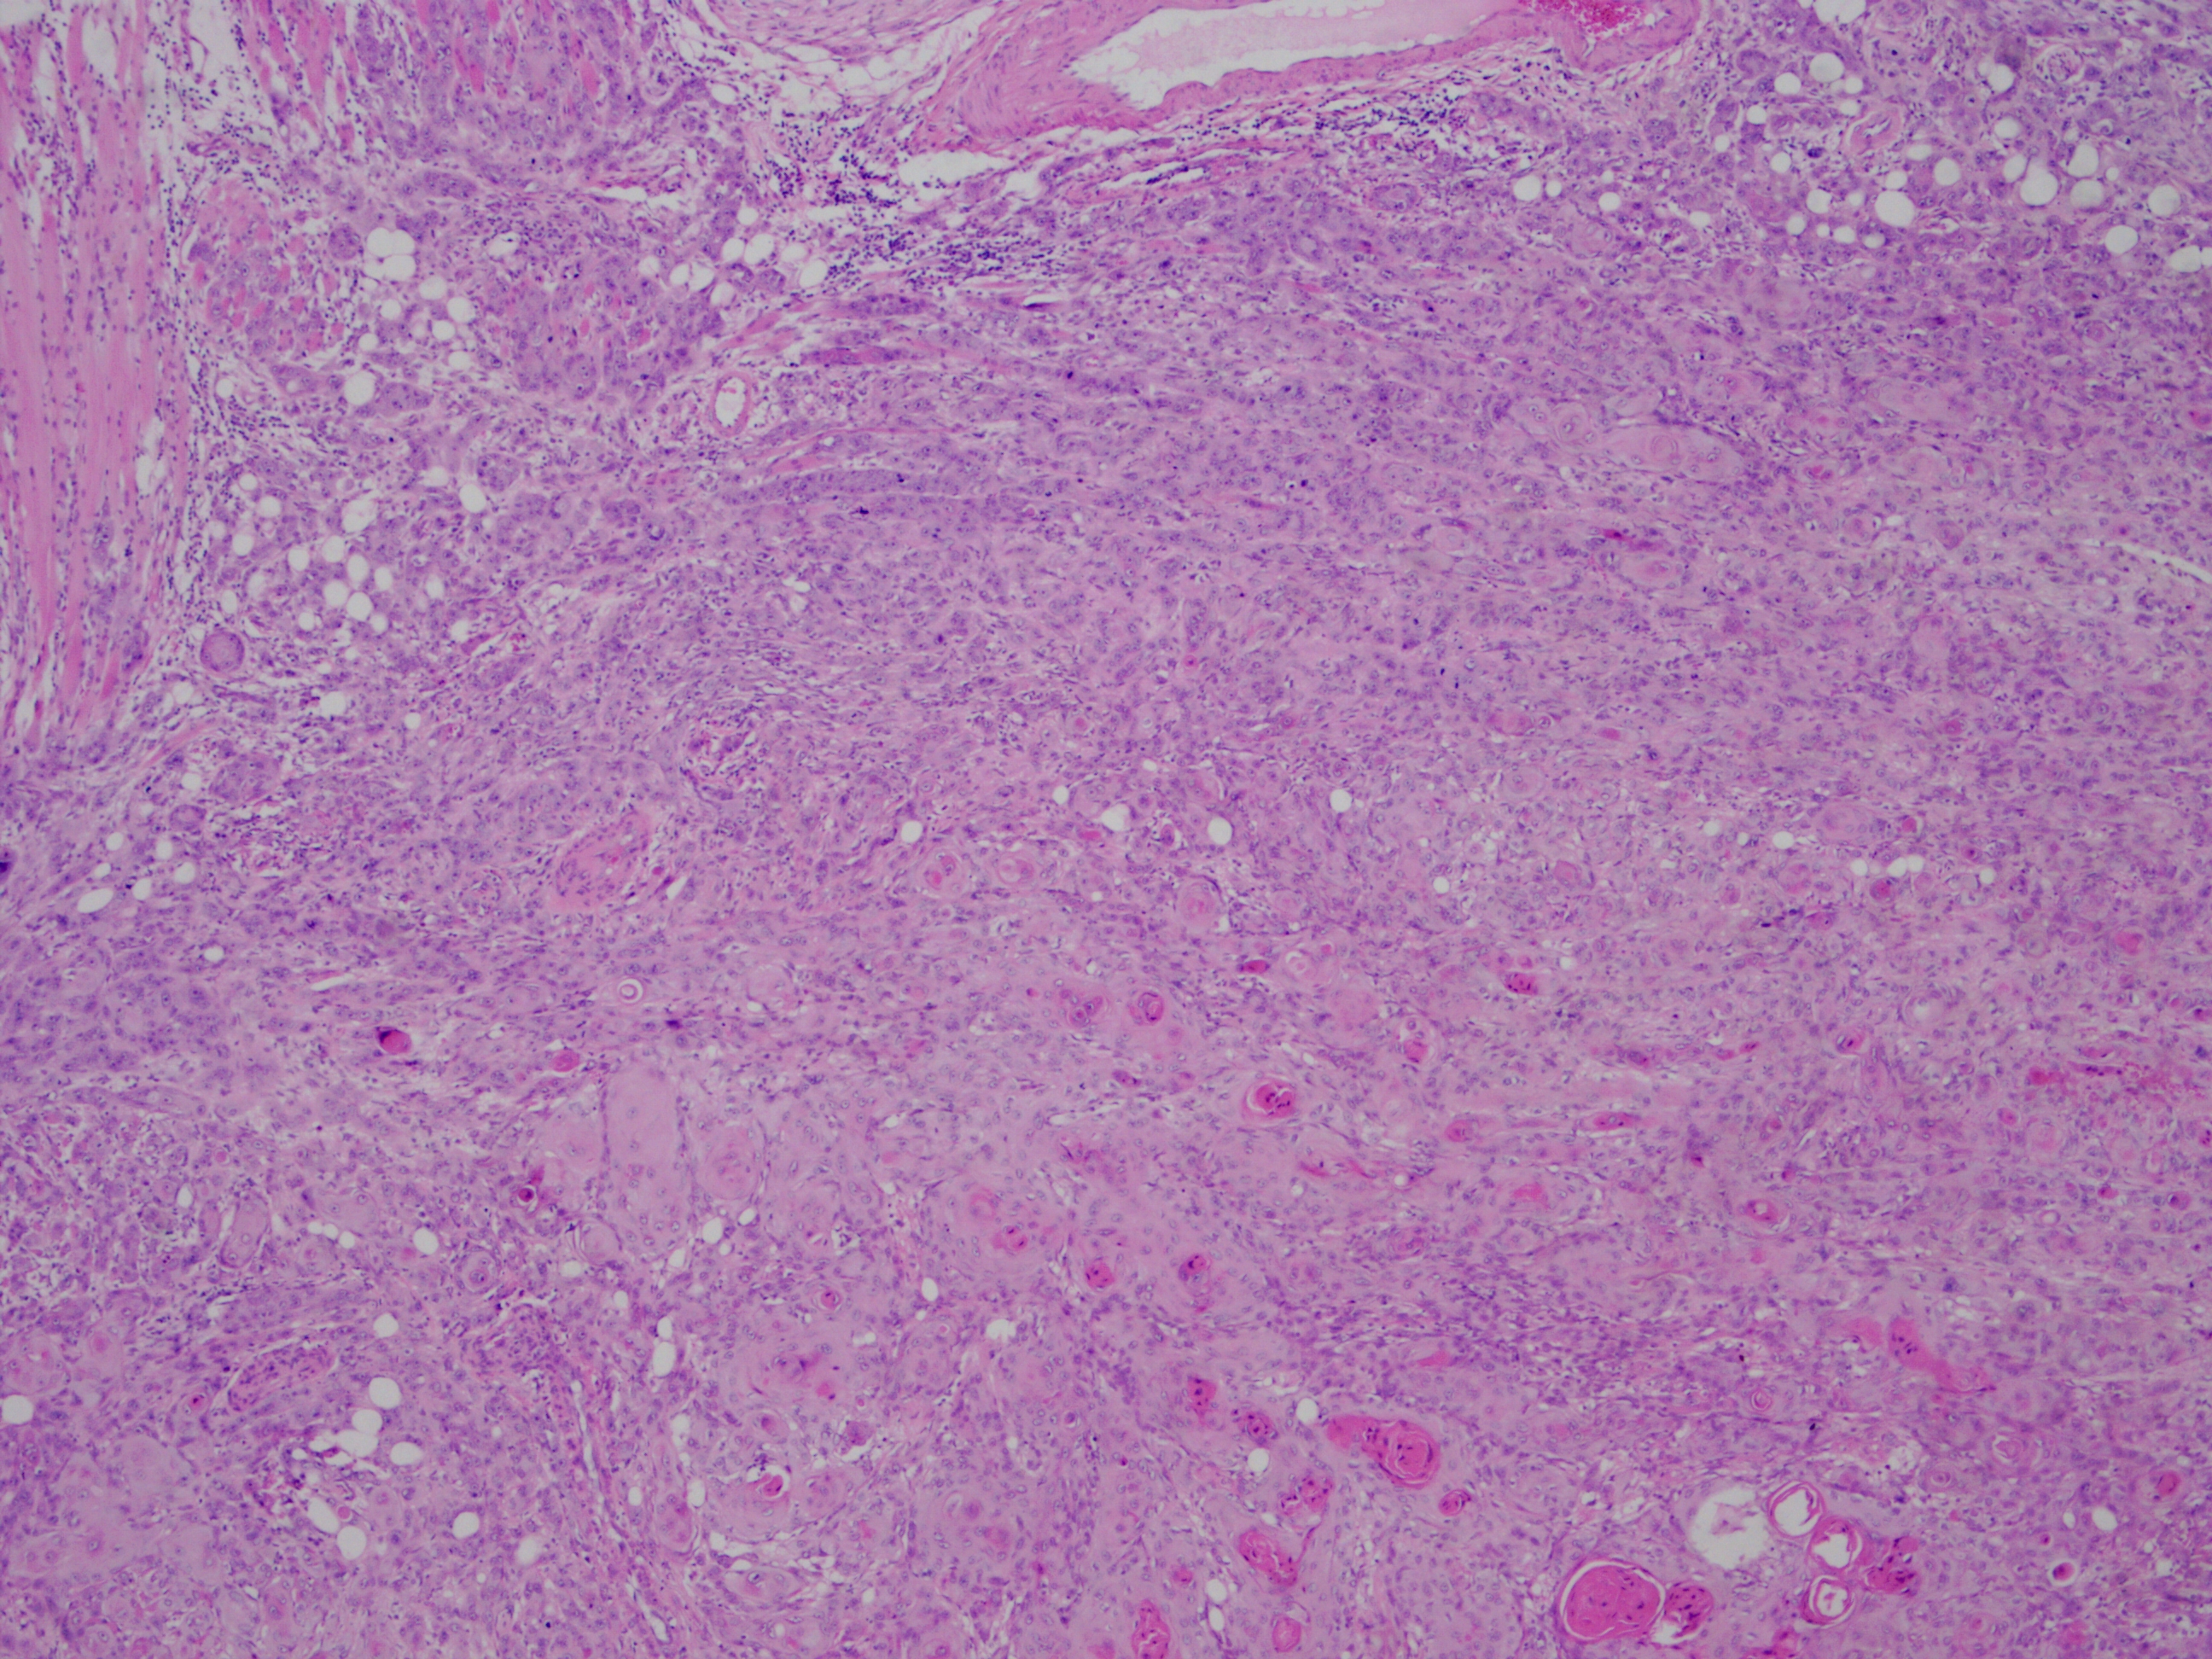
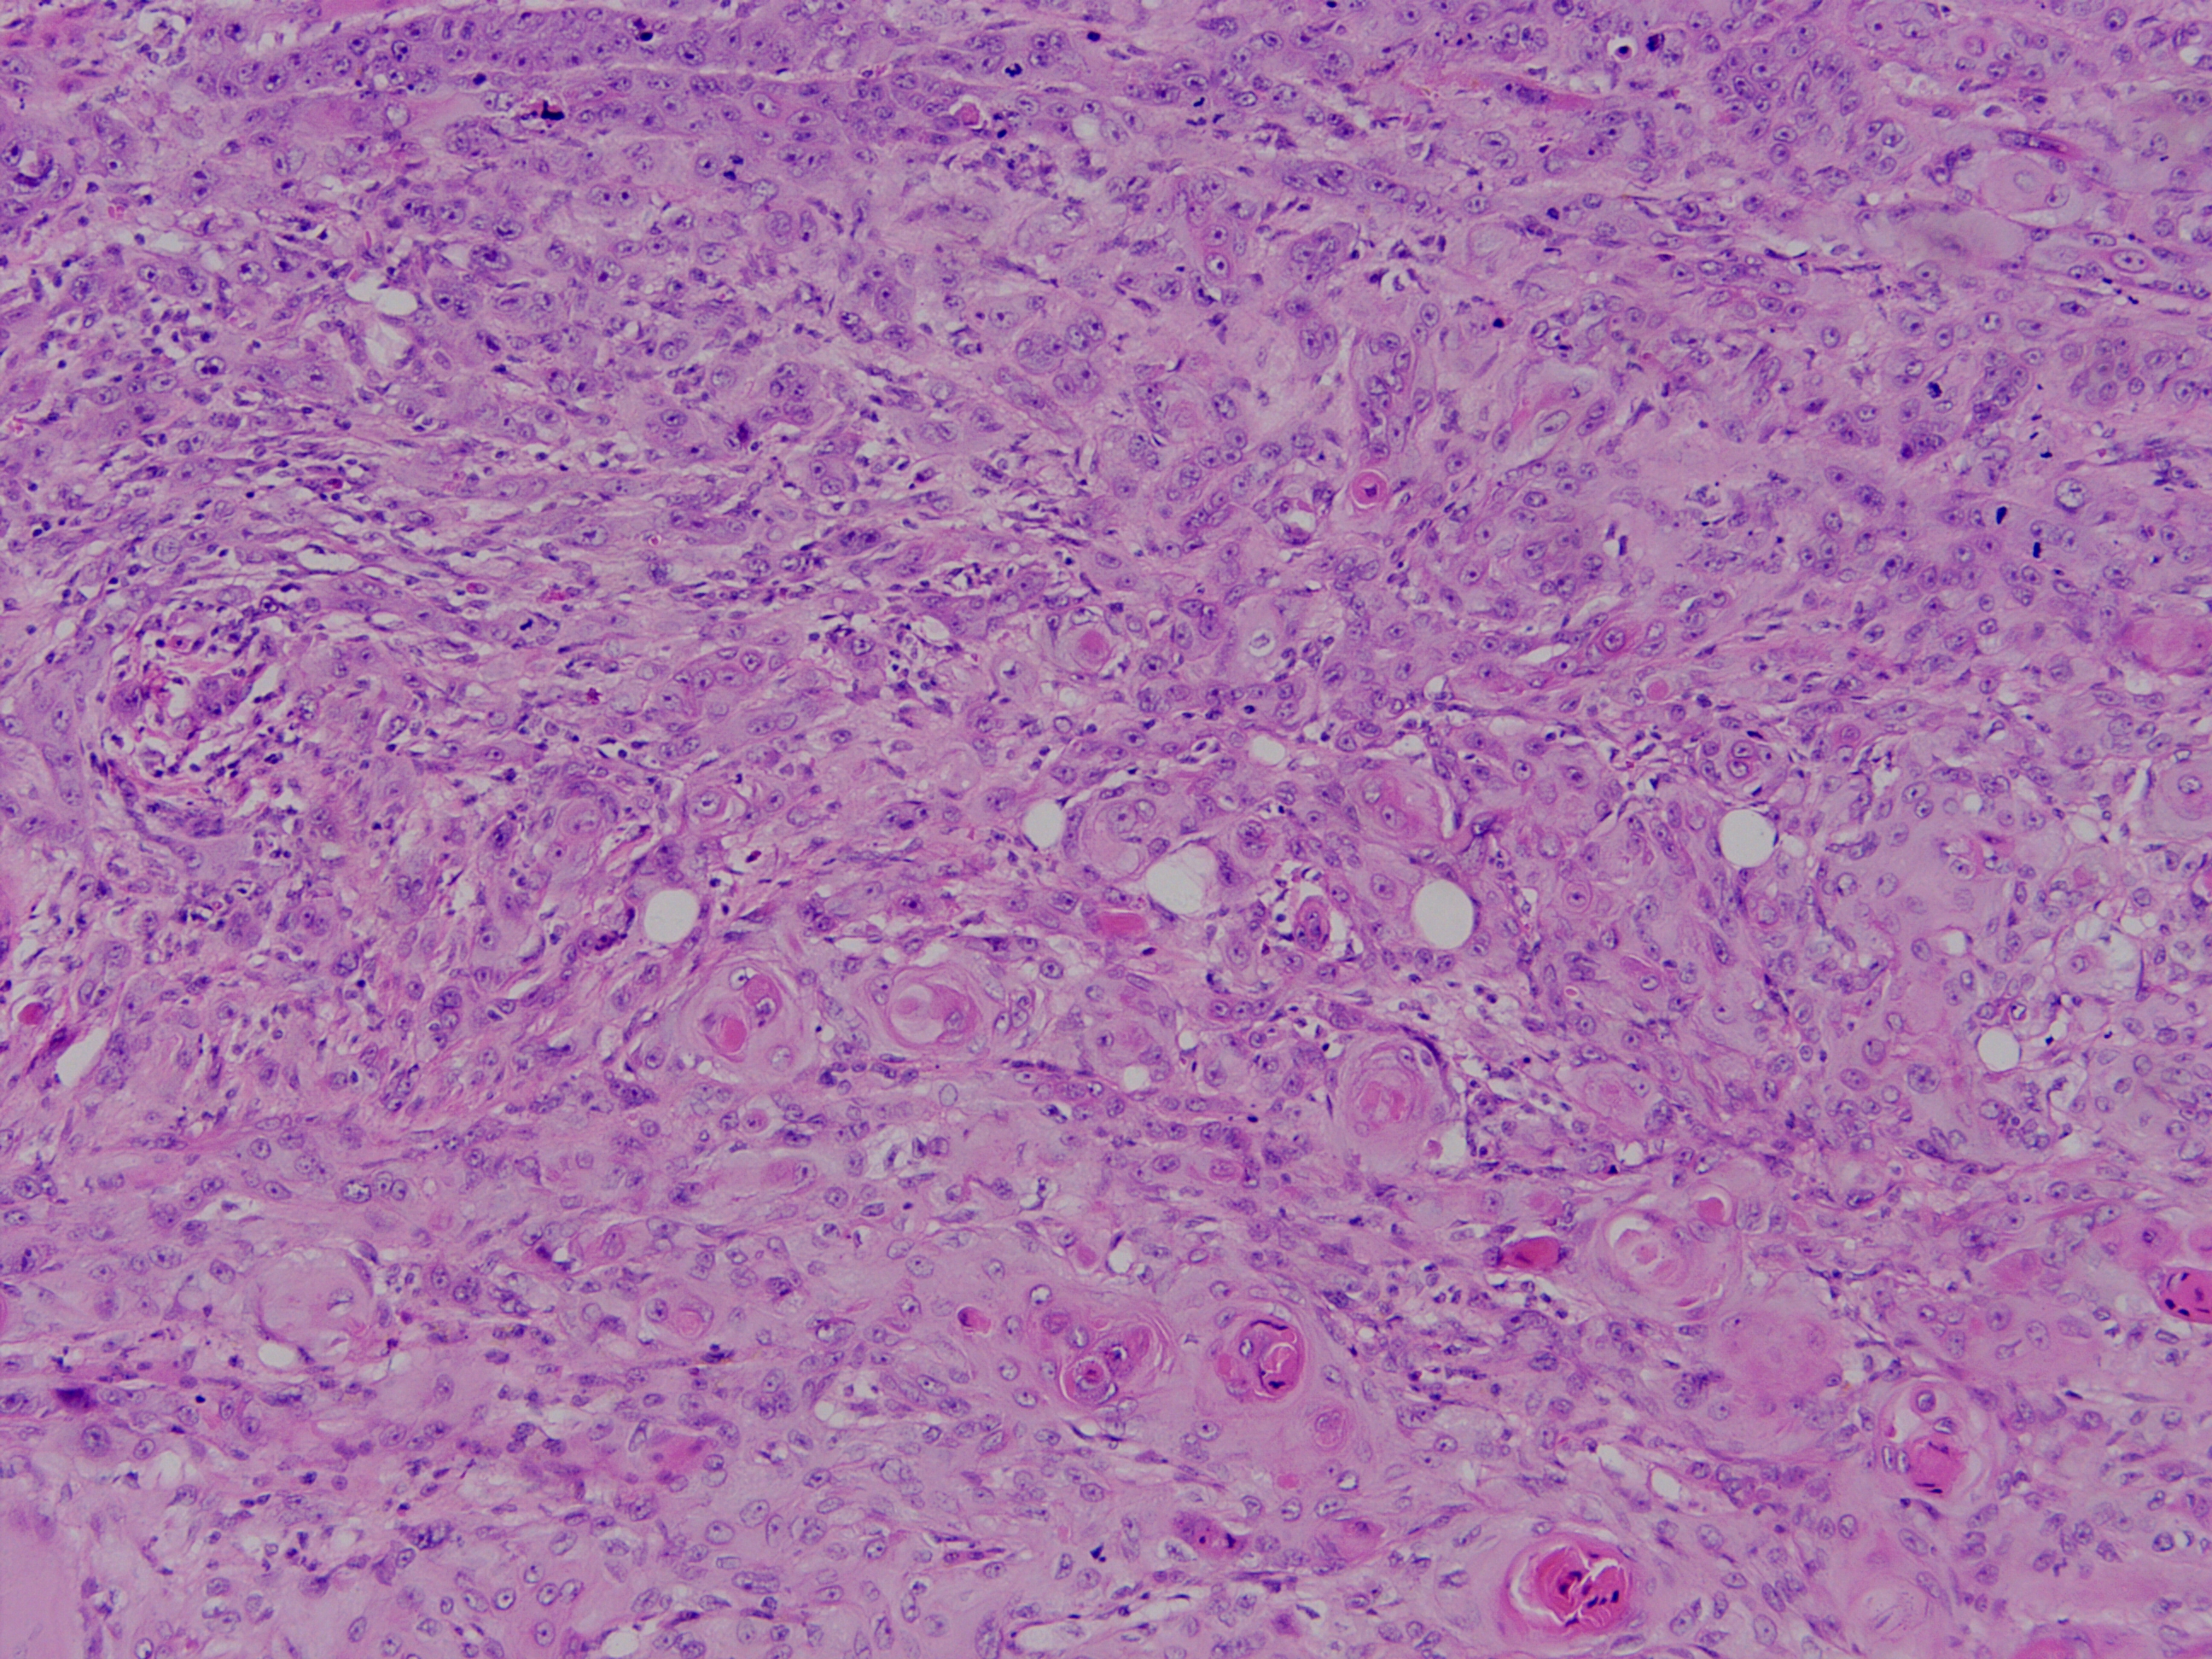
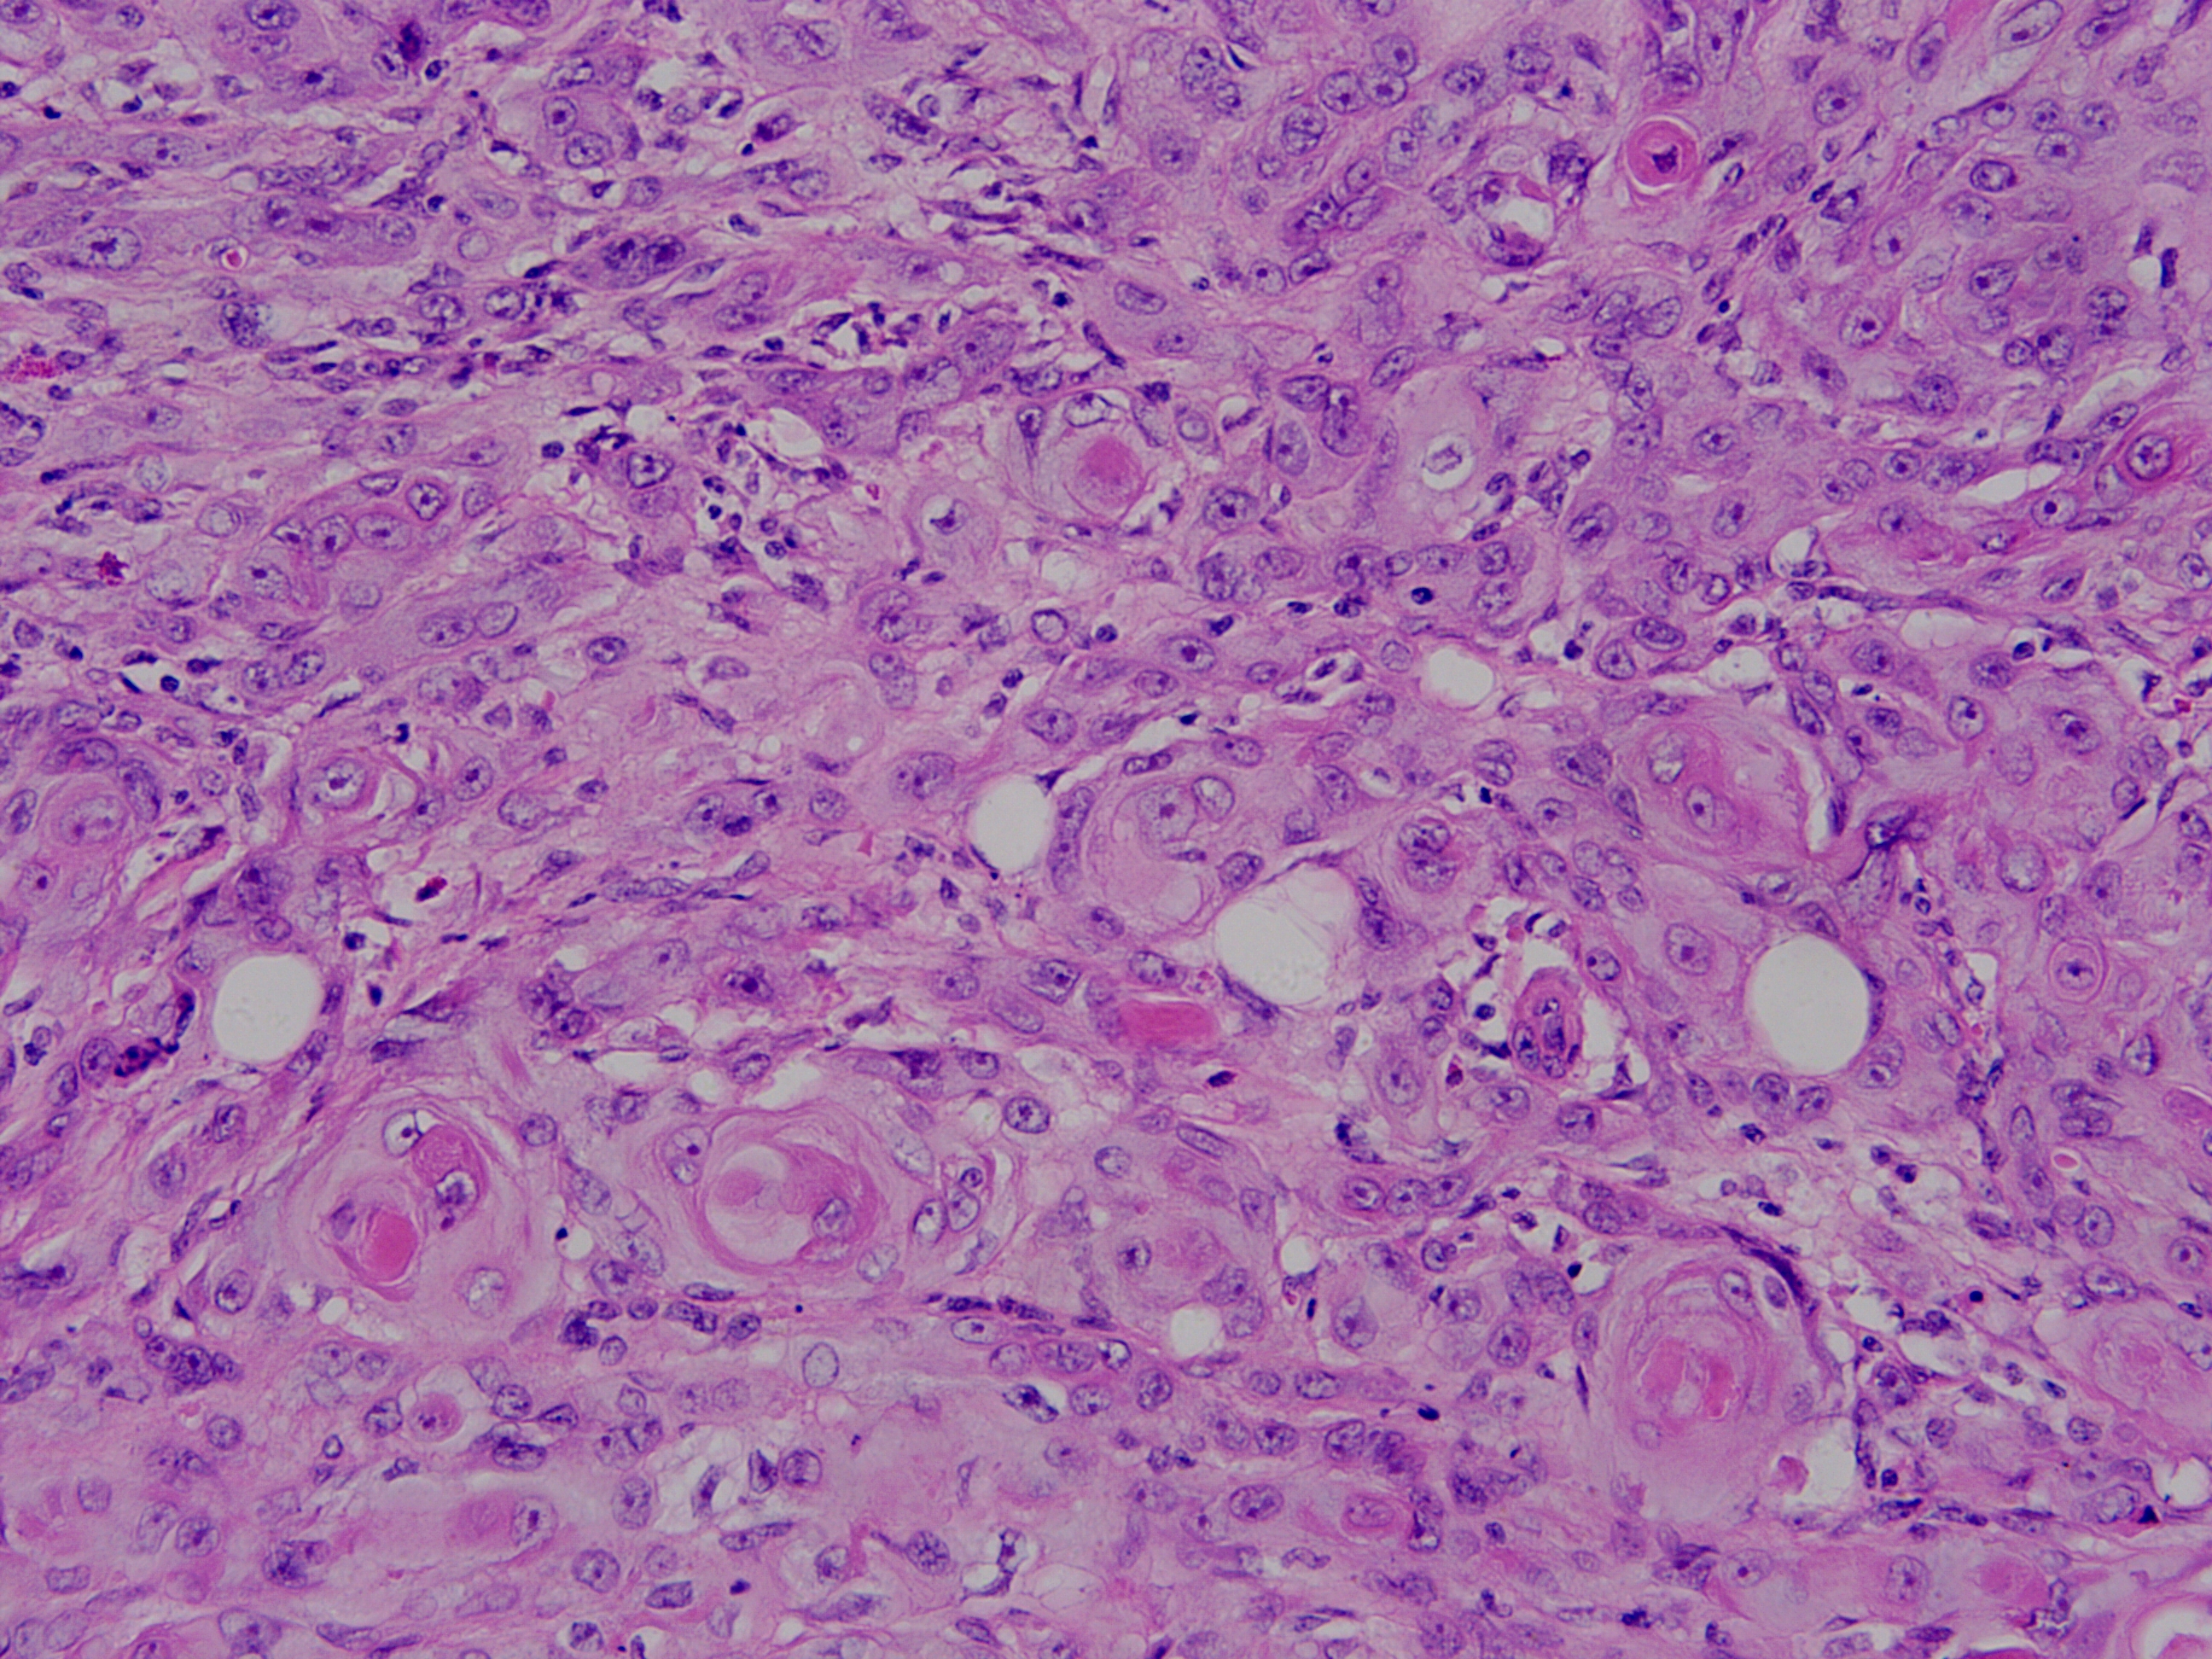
Paraffin section from the tongue, H&E: three views of one area from the core of the tumor using 4x, 10x and 20x objectives, in that order.
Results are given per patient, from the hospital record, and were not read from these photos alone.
The recorded diagnosis is moderately differentiated oral squamous cell carcinoma. The record notes perineural invasion and metastasis to head and neck lymph nodes. There is no record of intravascular tumor emboli. The resection margin was negative.